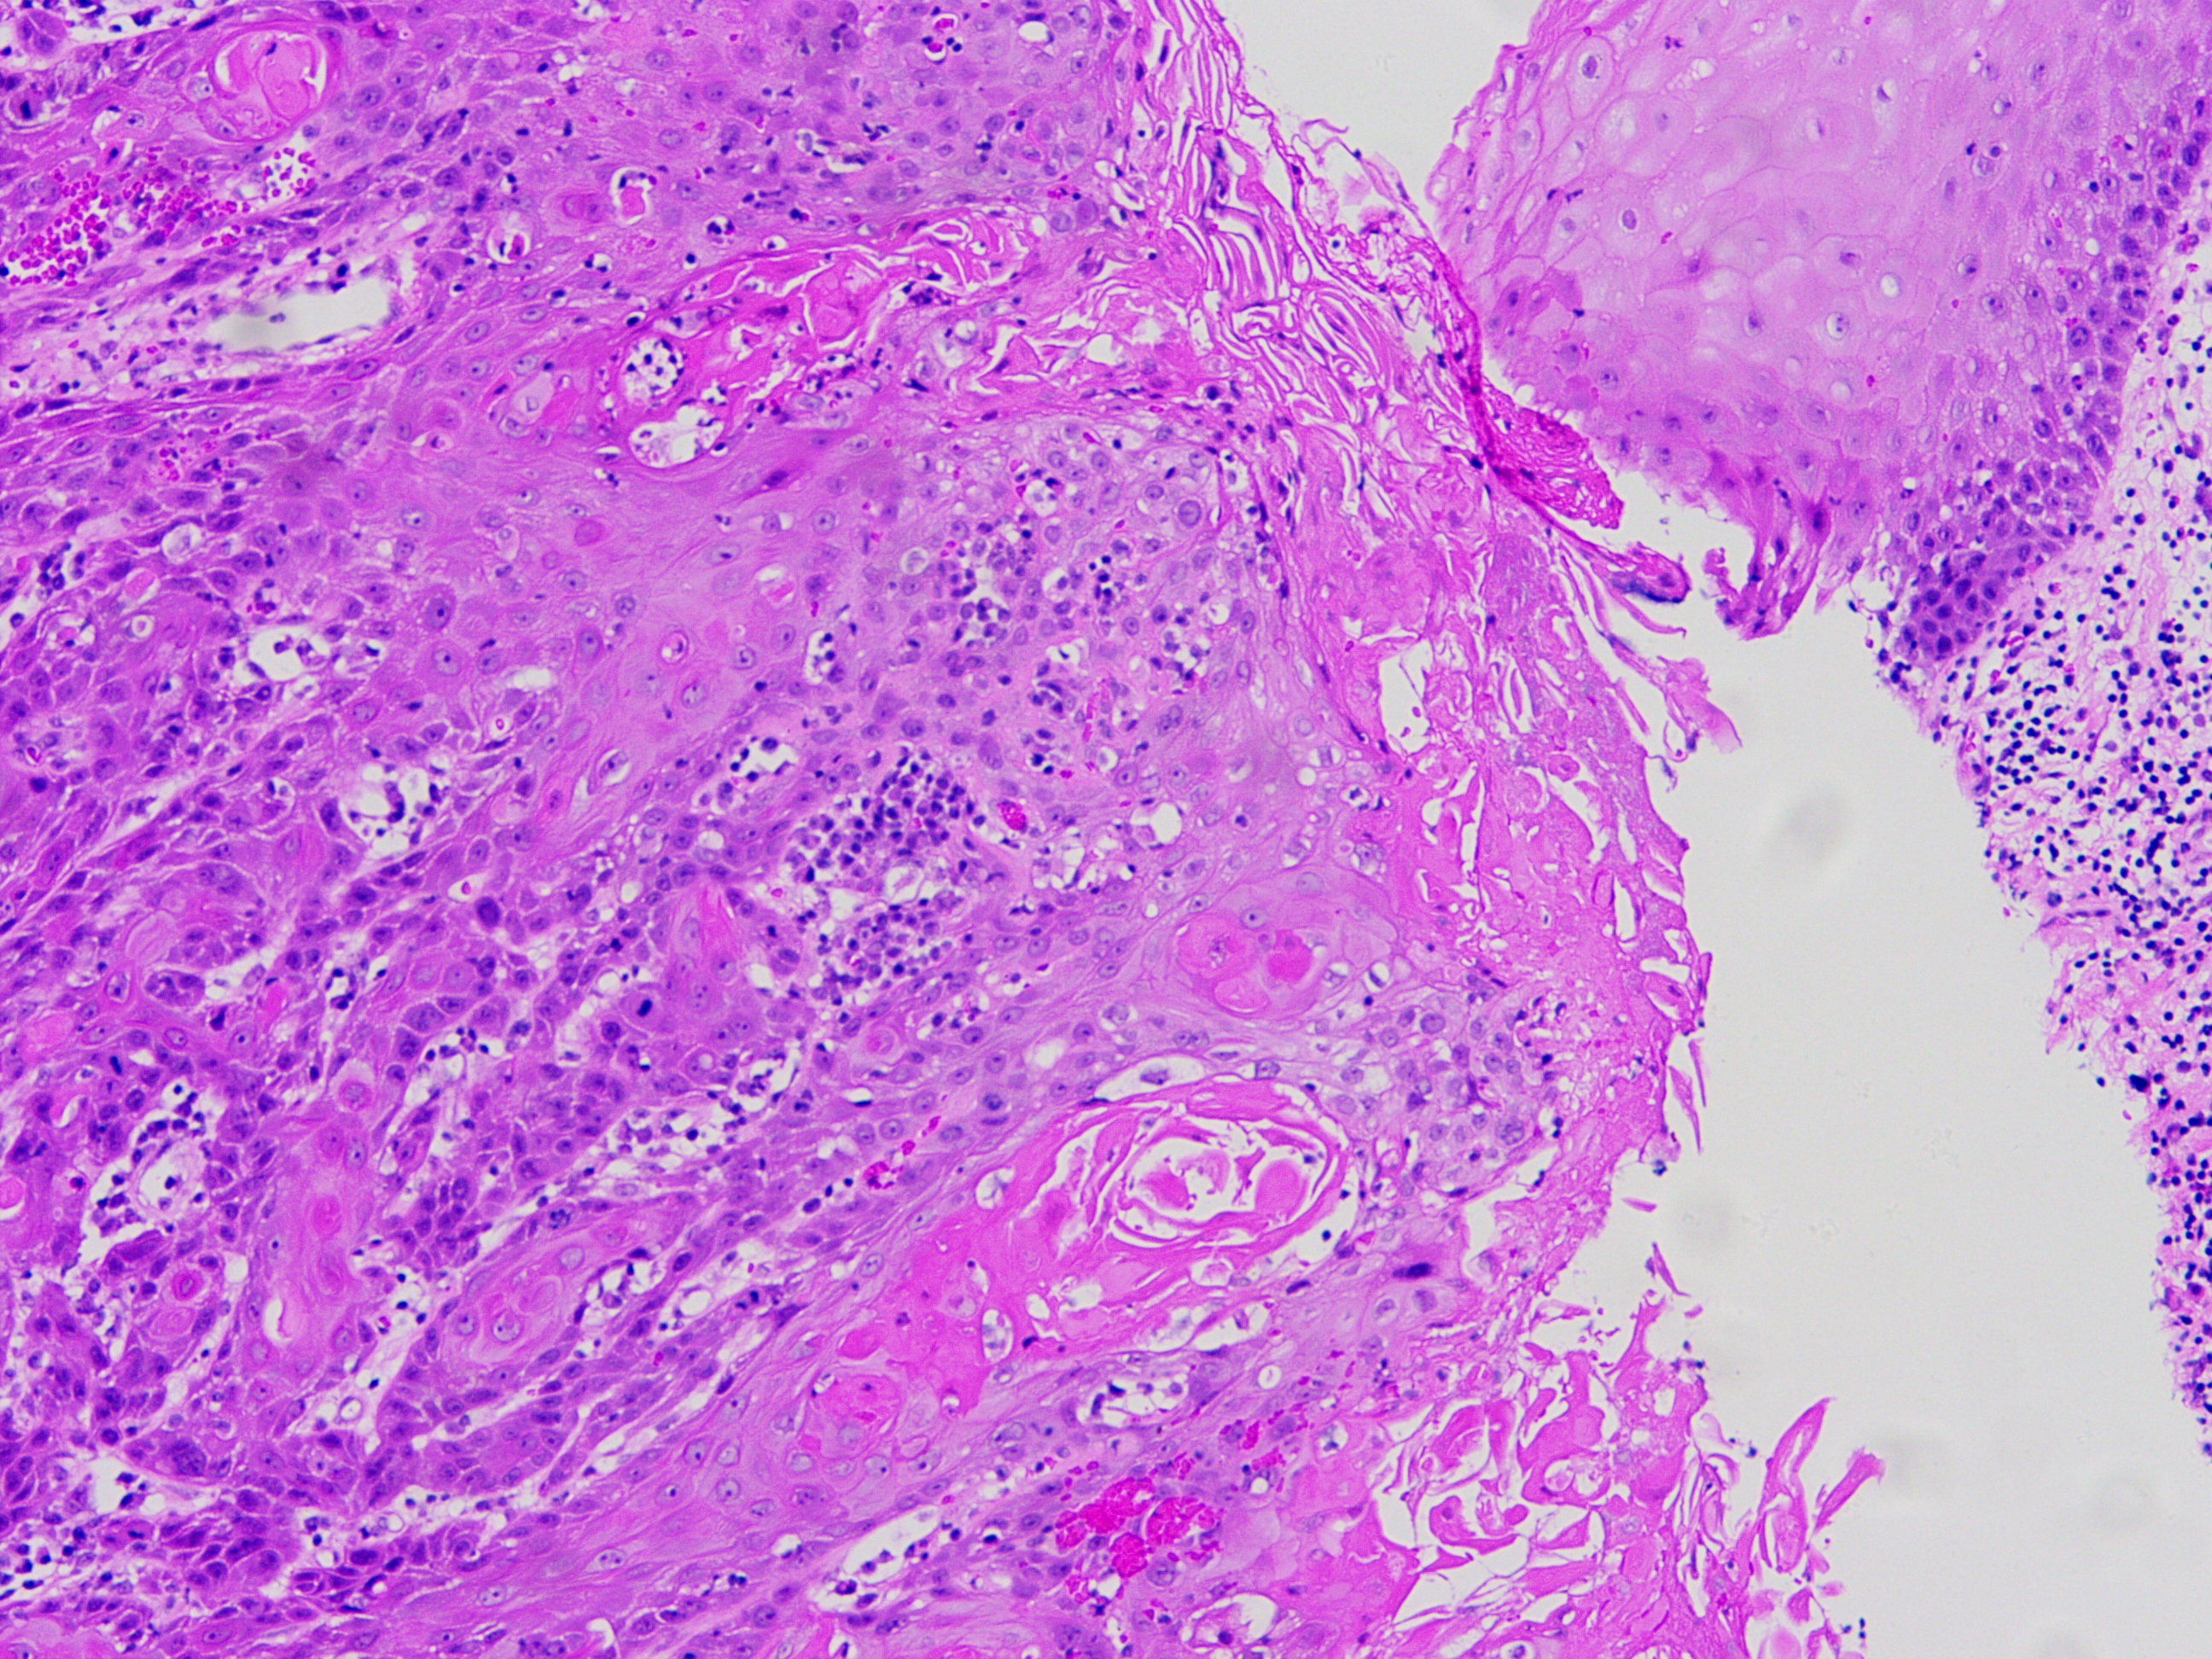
(H&E, original magnification ×100)
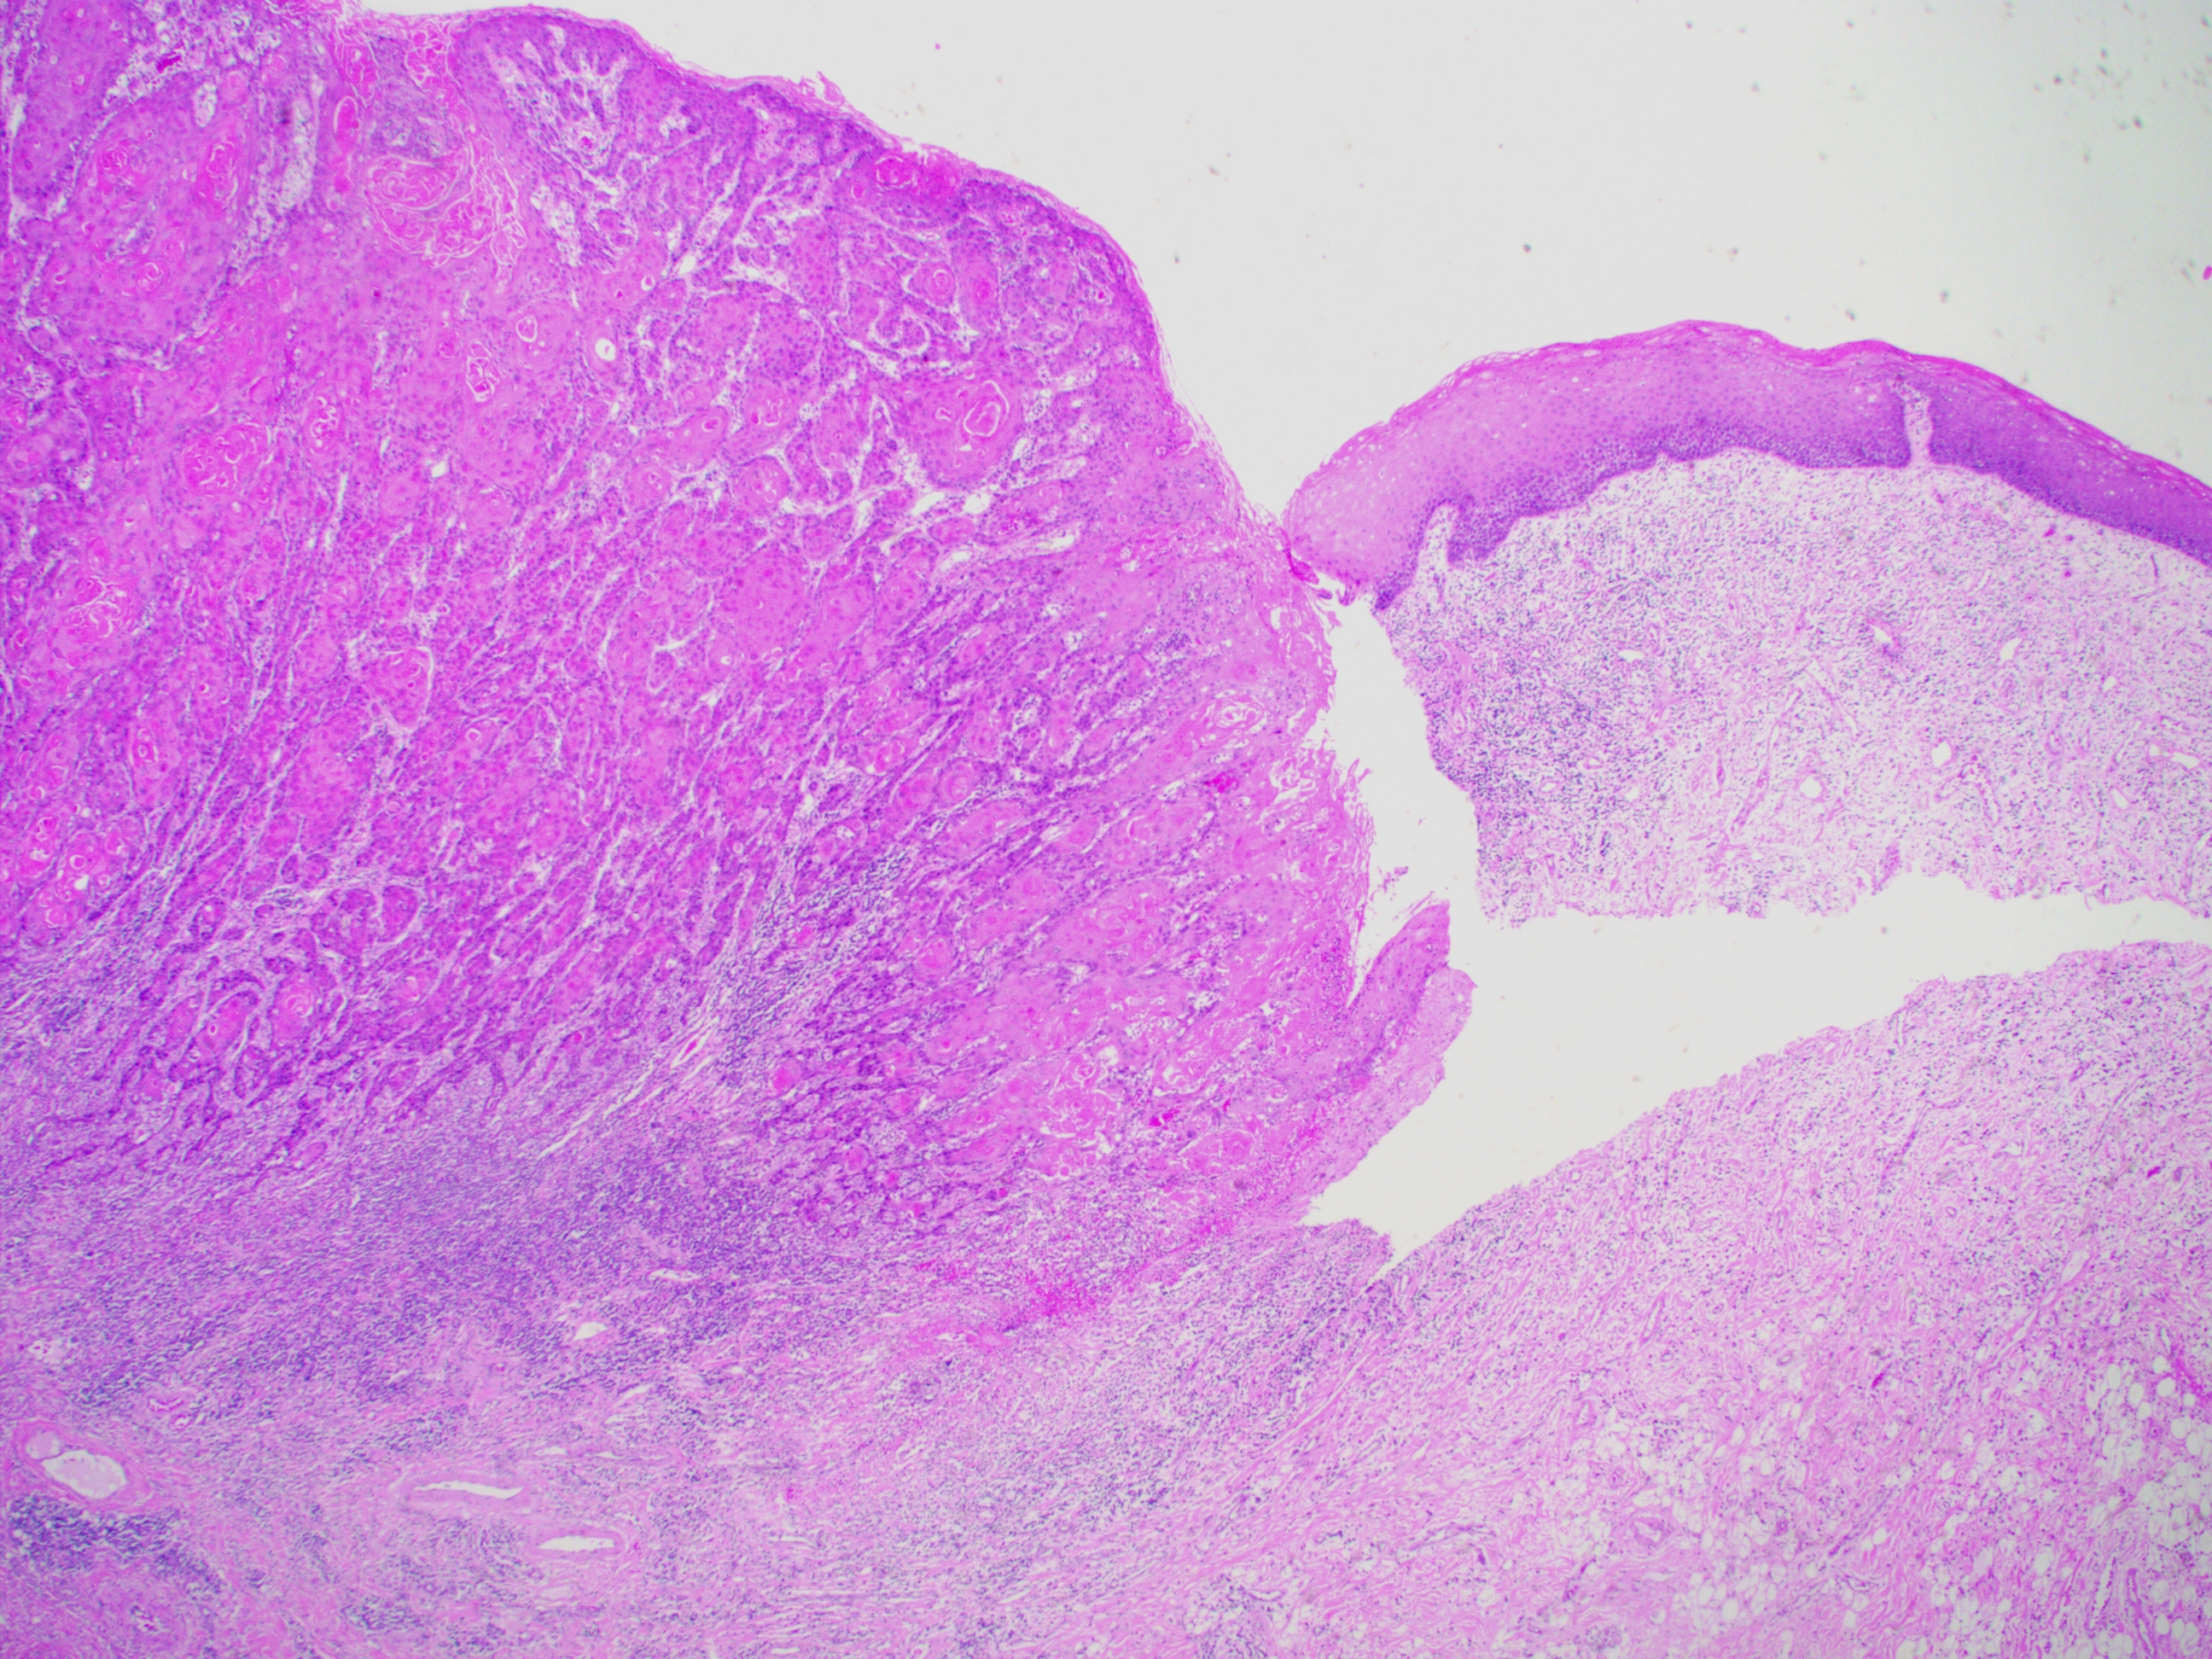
(H&E, original magnification ×20)
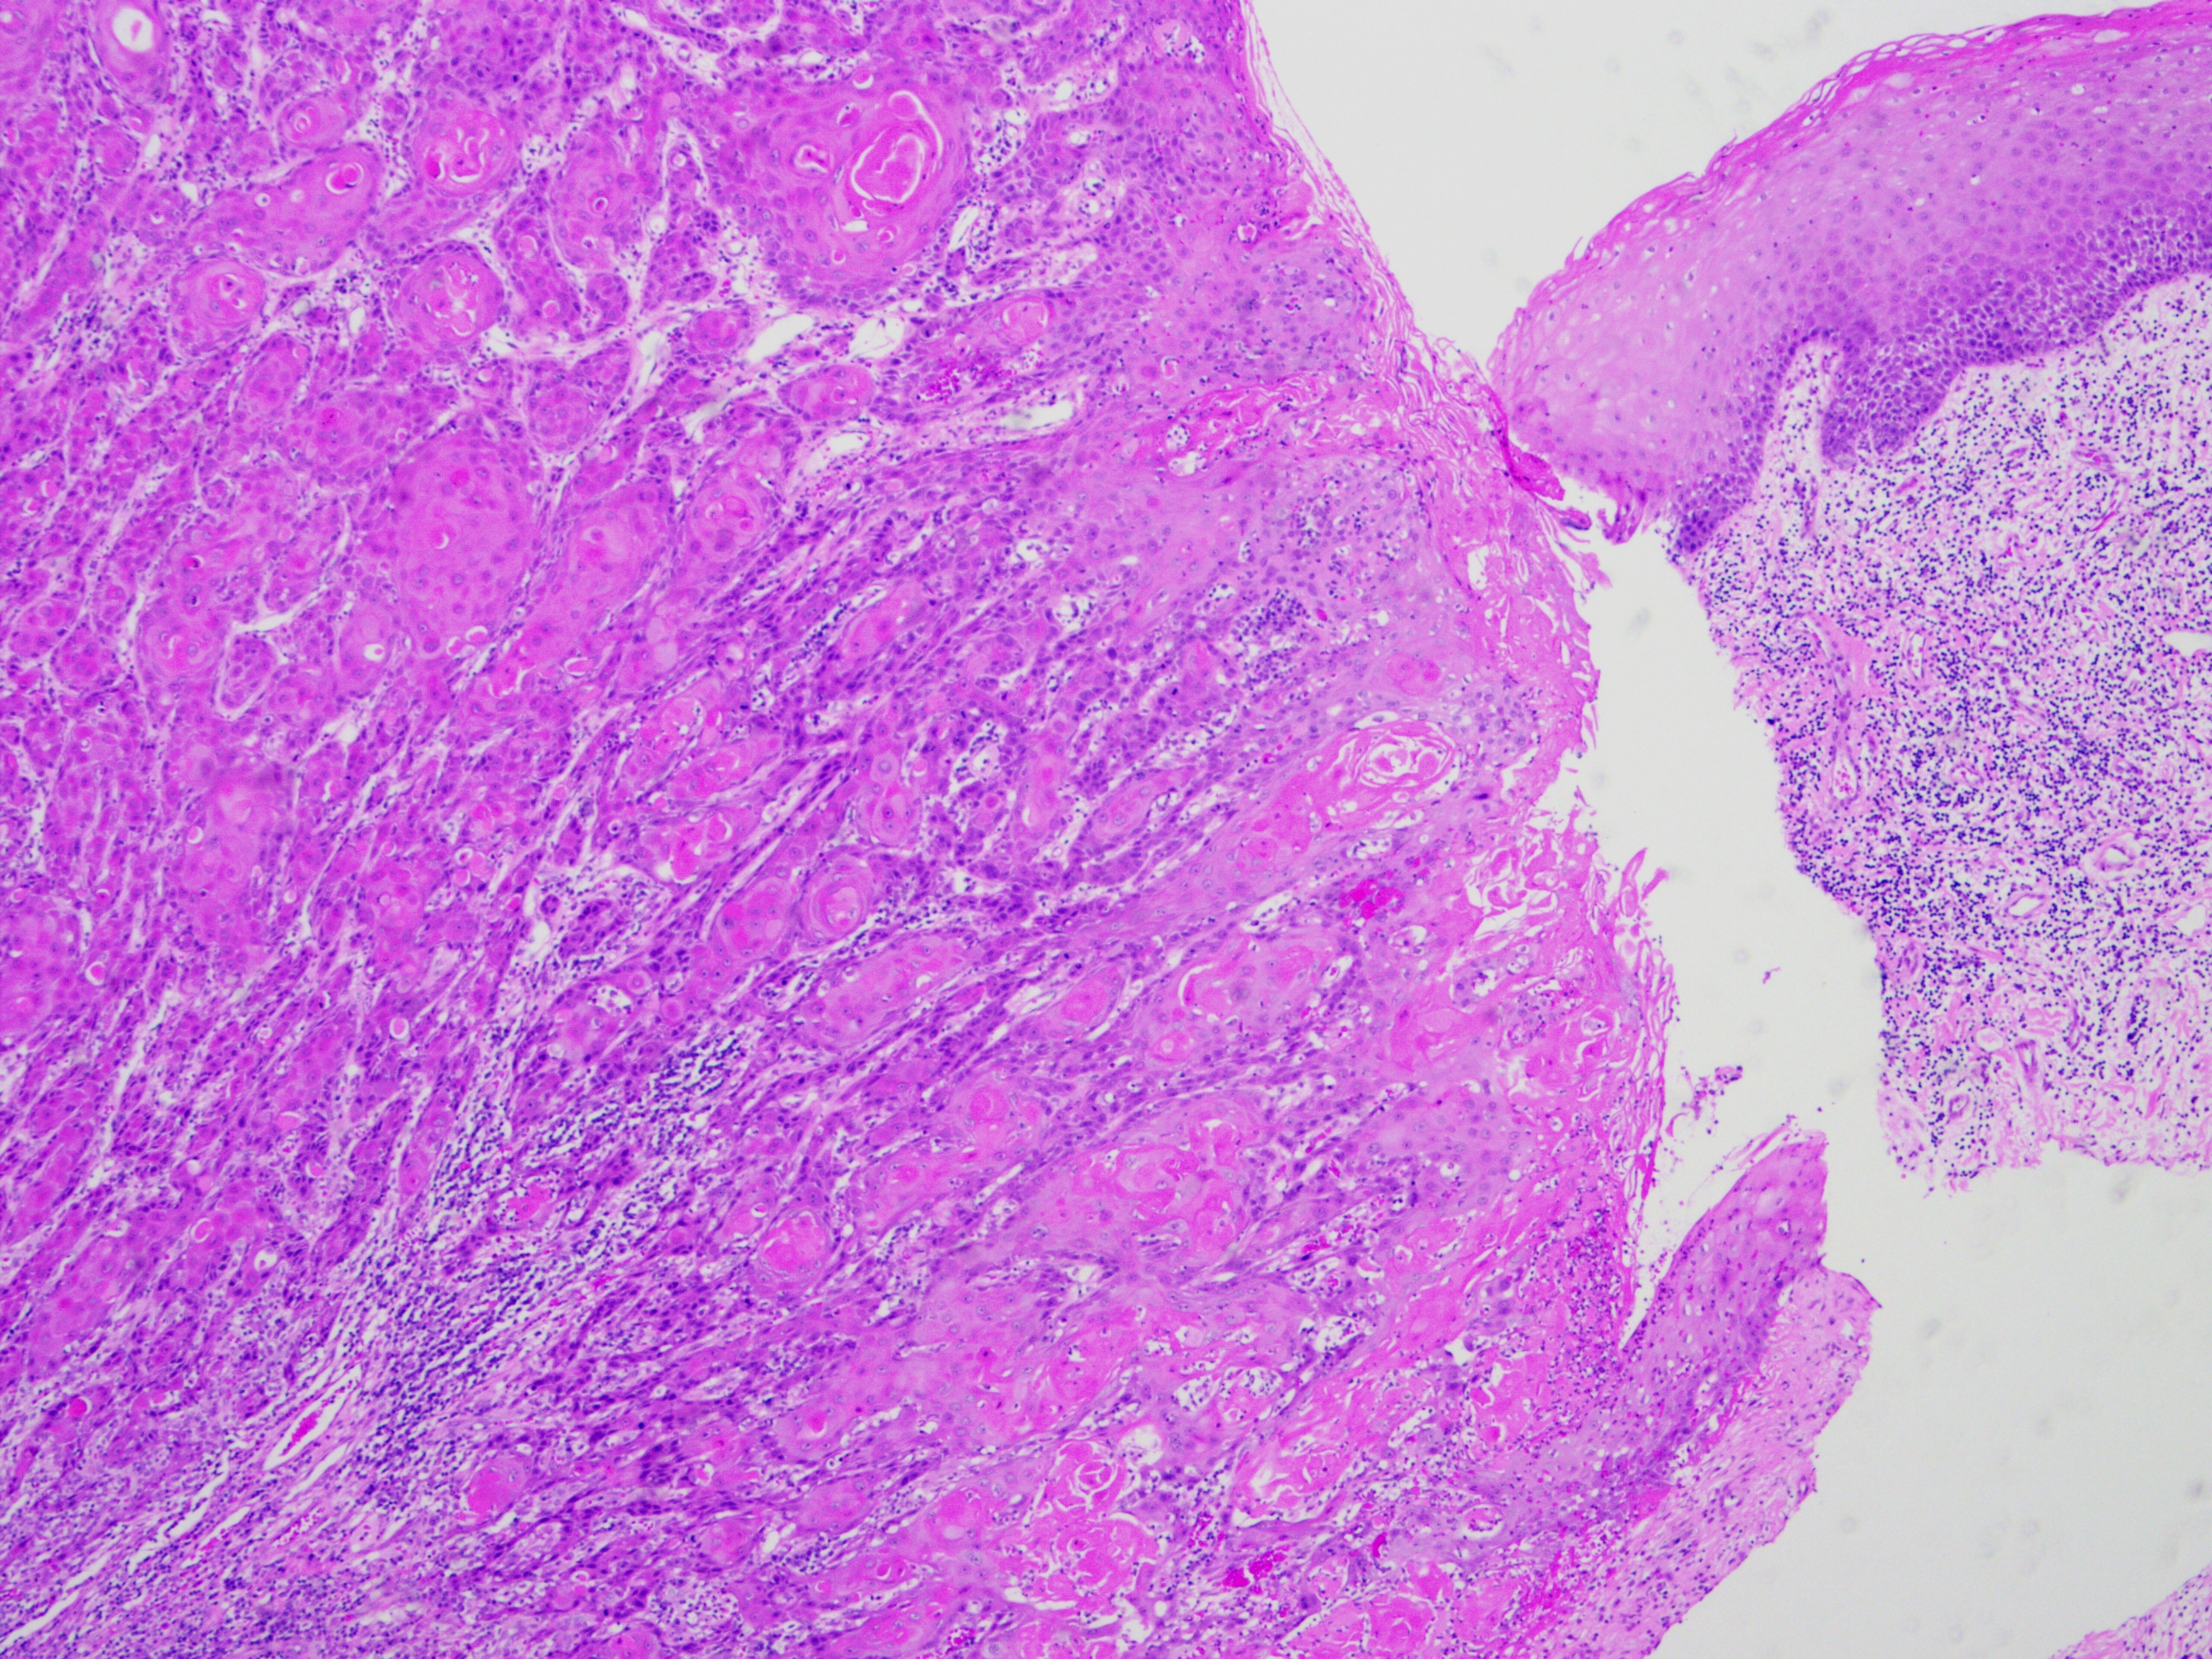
(H&E, original magnification ×40)
H&E-stained tissue from a patient who had surgery for a lesion of the inner cheek. The photos show the lesion.
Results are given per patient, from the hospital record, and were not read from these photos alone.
{
  "diagnosis": "oral squamous cell carcinoma",
  "differentiation": "well differentiated",
  "recorded_in_chart": {
    "perineural_invasion": false,
    "vascular_invasion": false,
    "lymph_node_metastasis": false,
    "surgical_margin": "negative"
  }
}